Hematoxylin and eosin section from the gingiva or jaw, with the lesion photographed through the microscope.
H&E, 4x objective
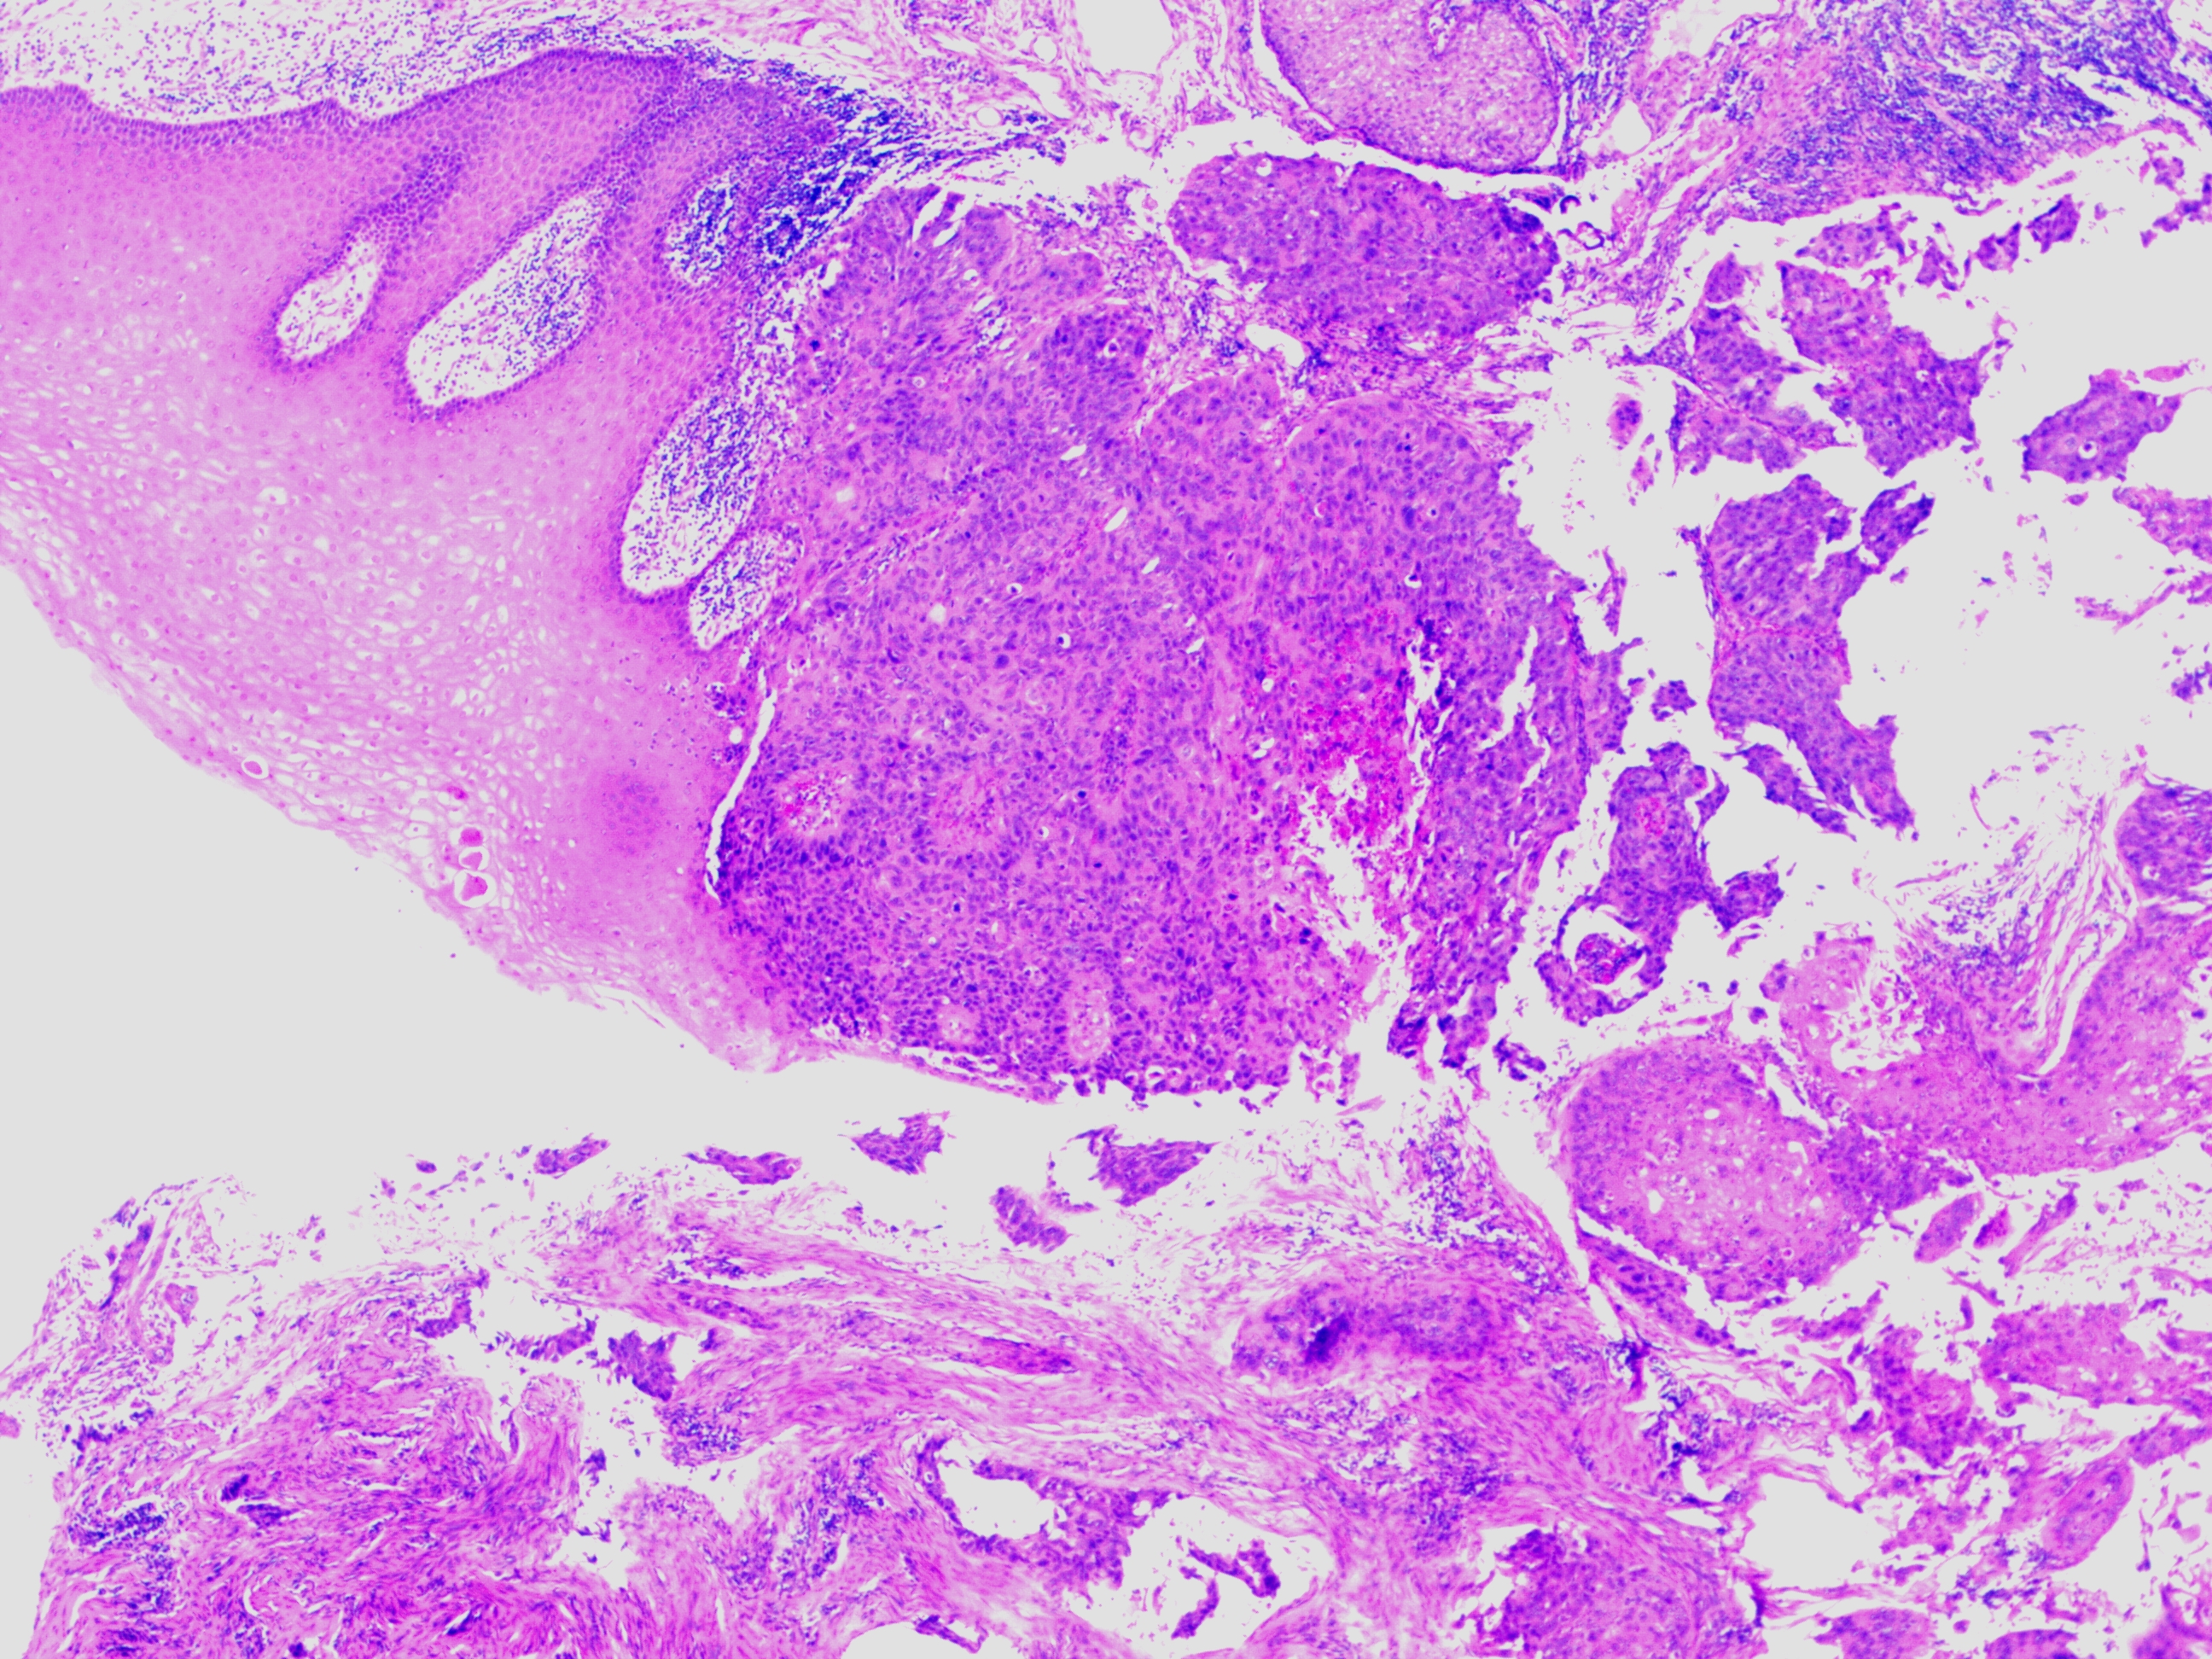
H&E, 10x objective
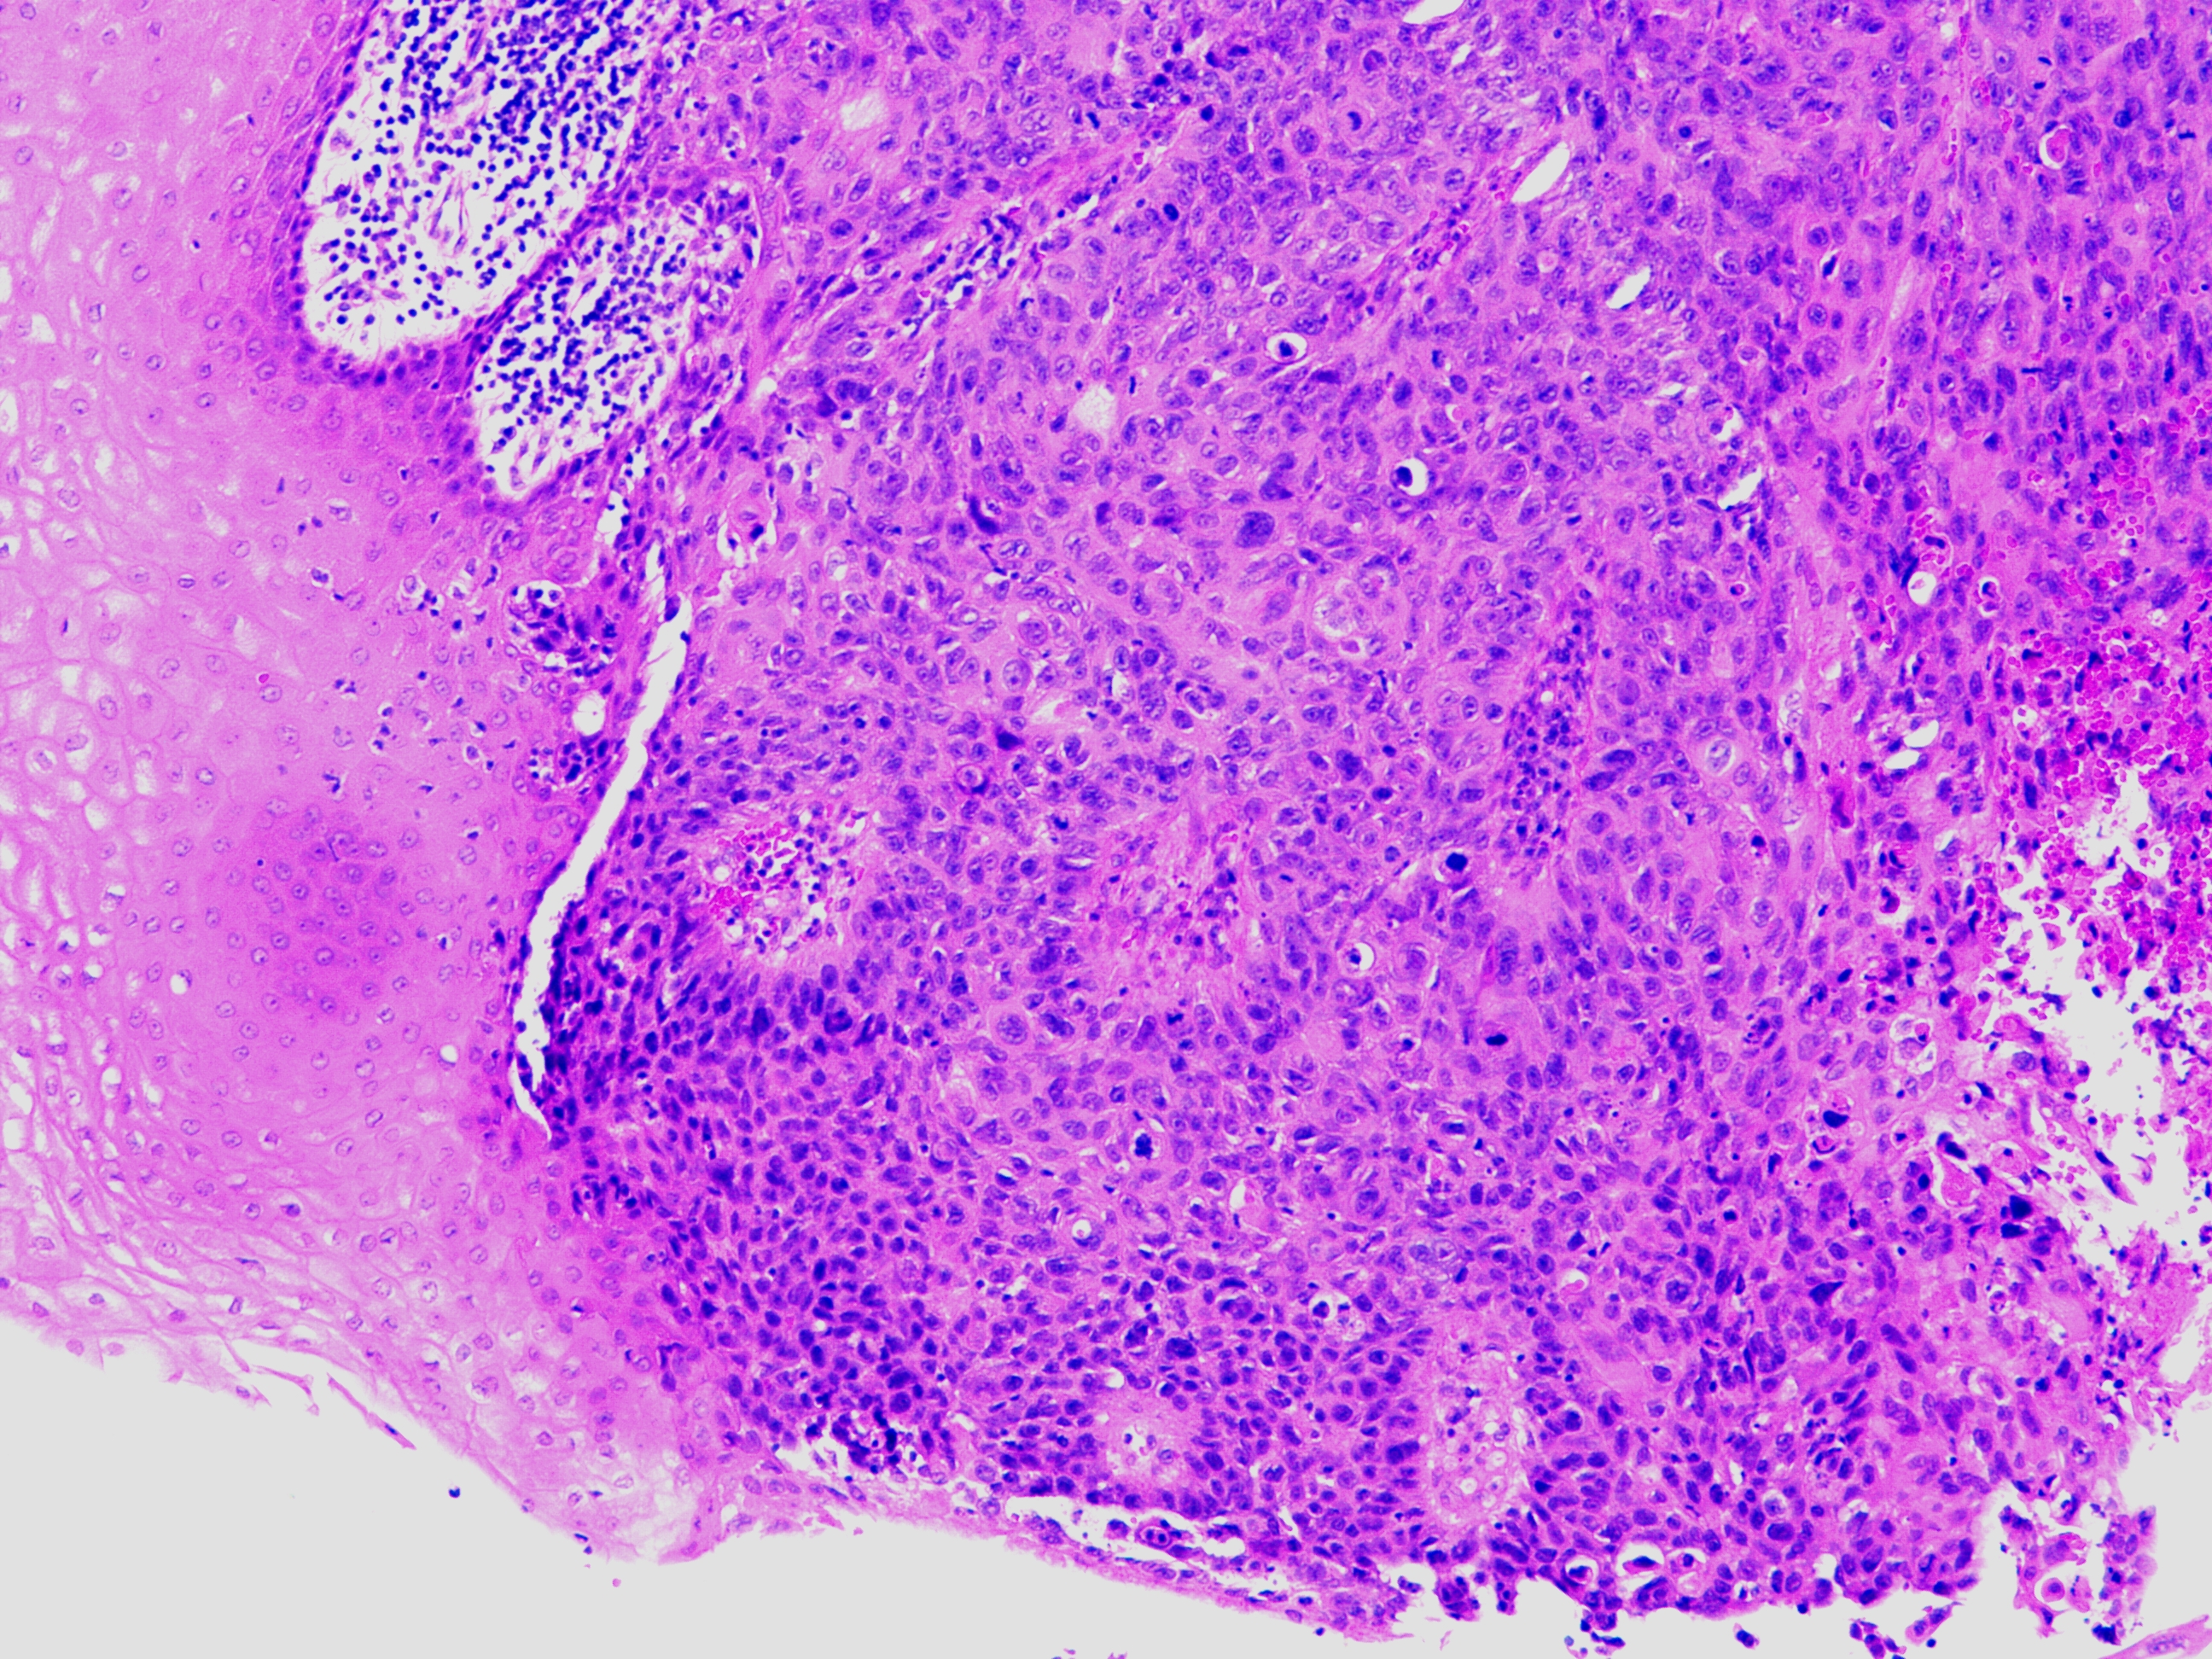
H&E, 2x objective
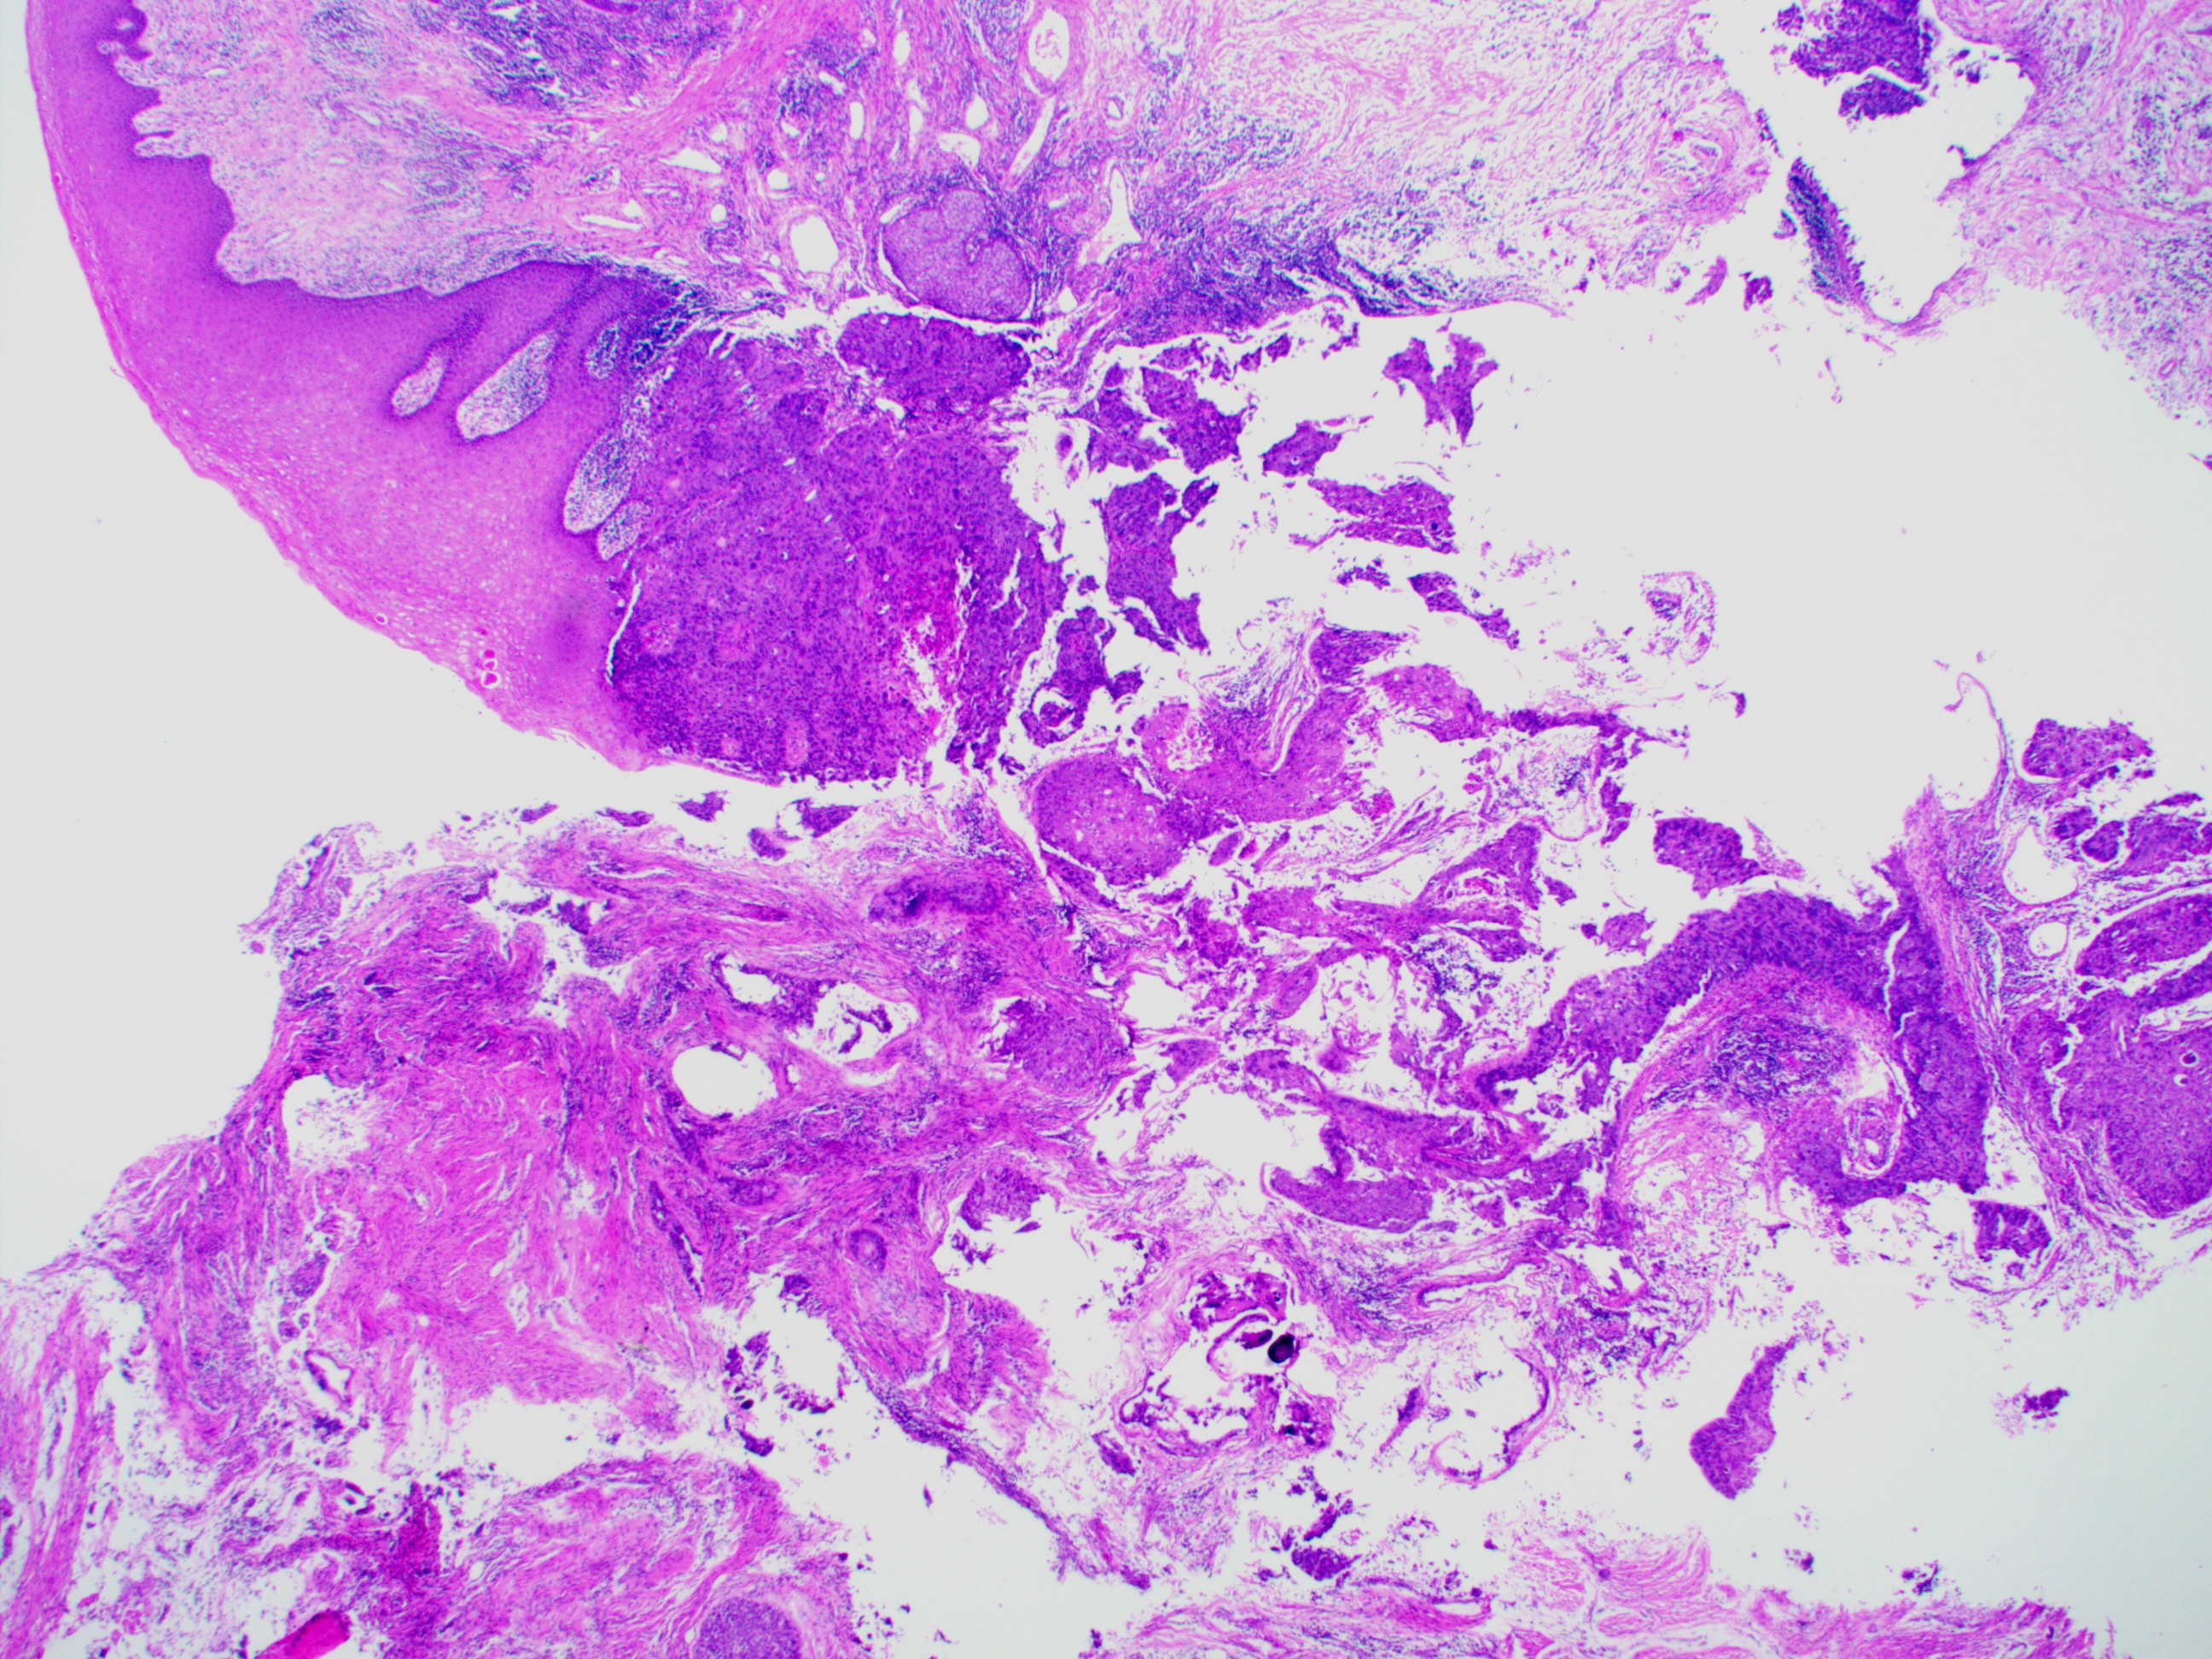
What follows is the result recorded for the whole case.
The patient's tumor was reported as poorly differentiated squamous cell carcinoma (G3).